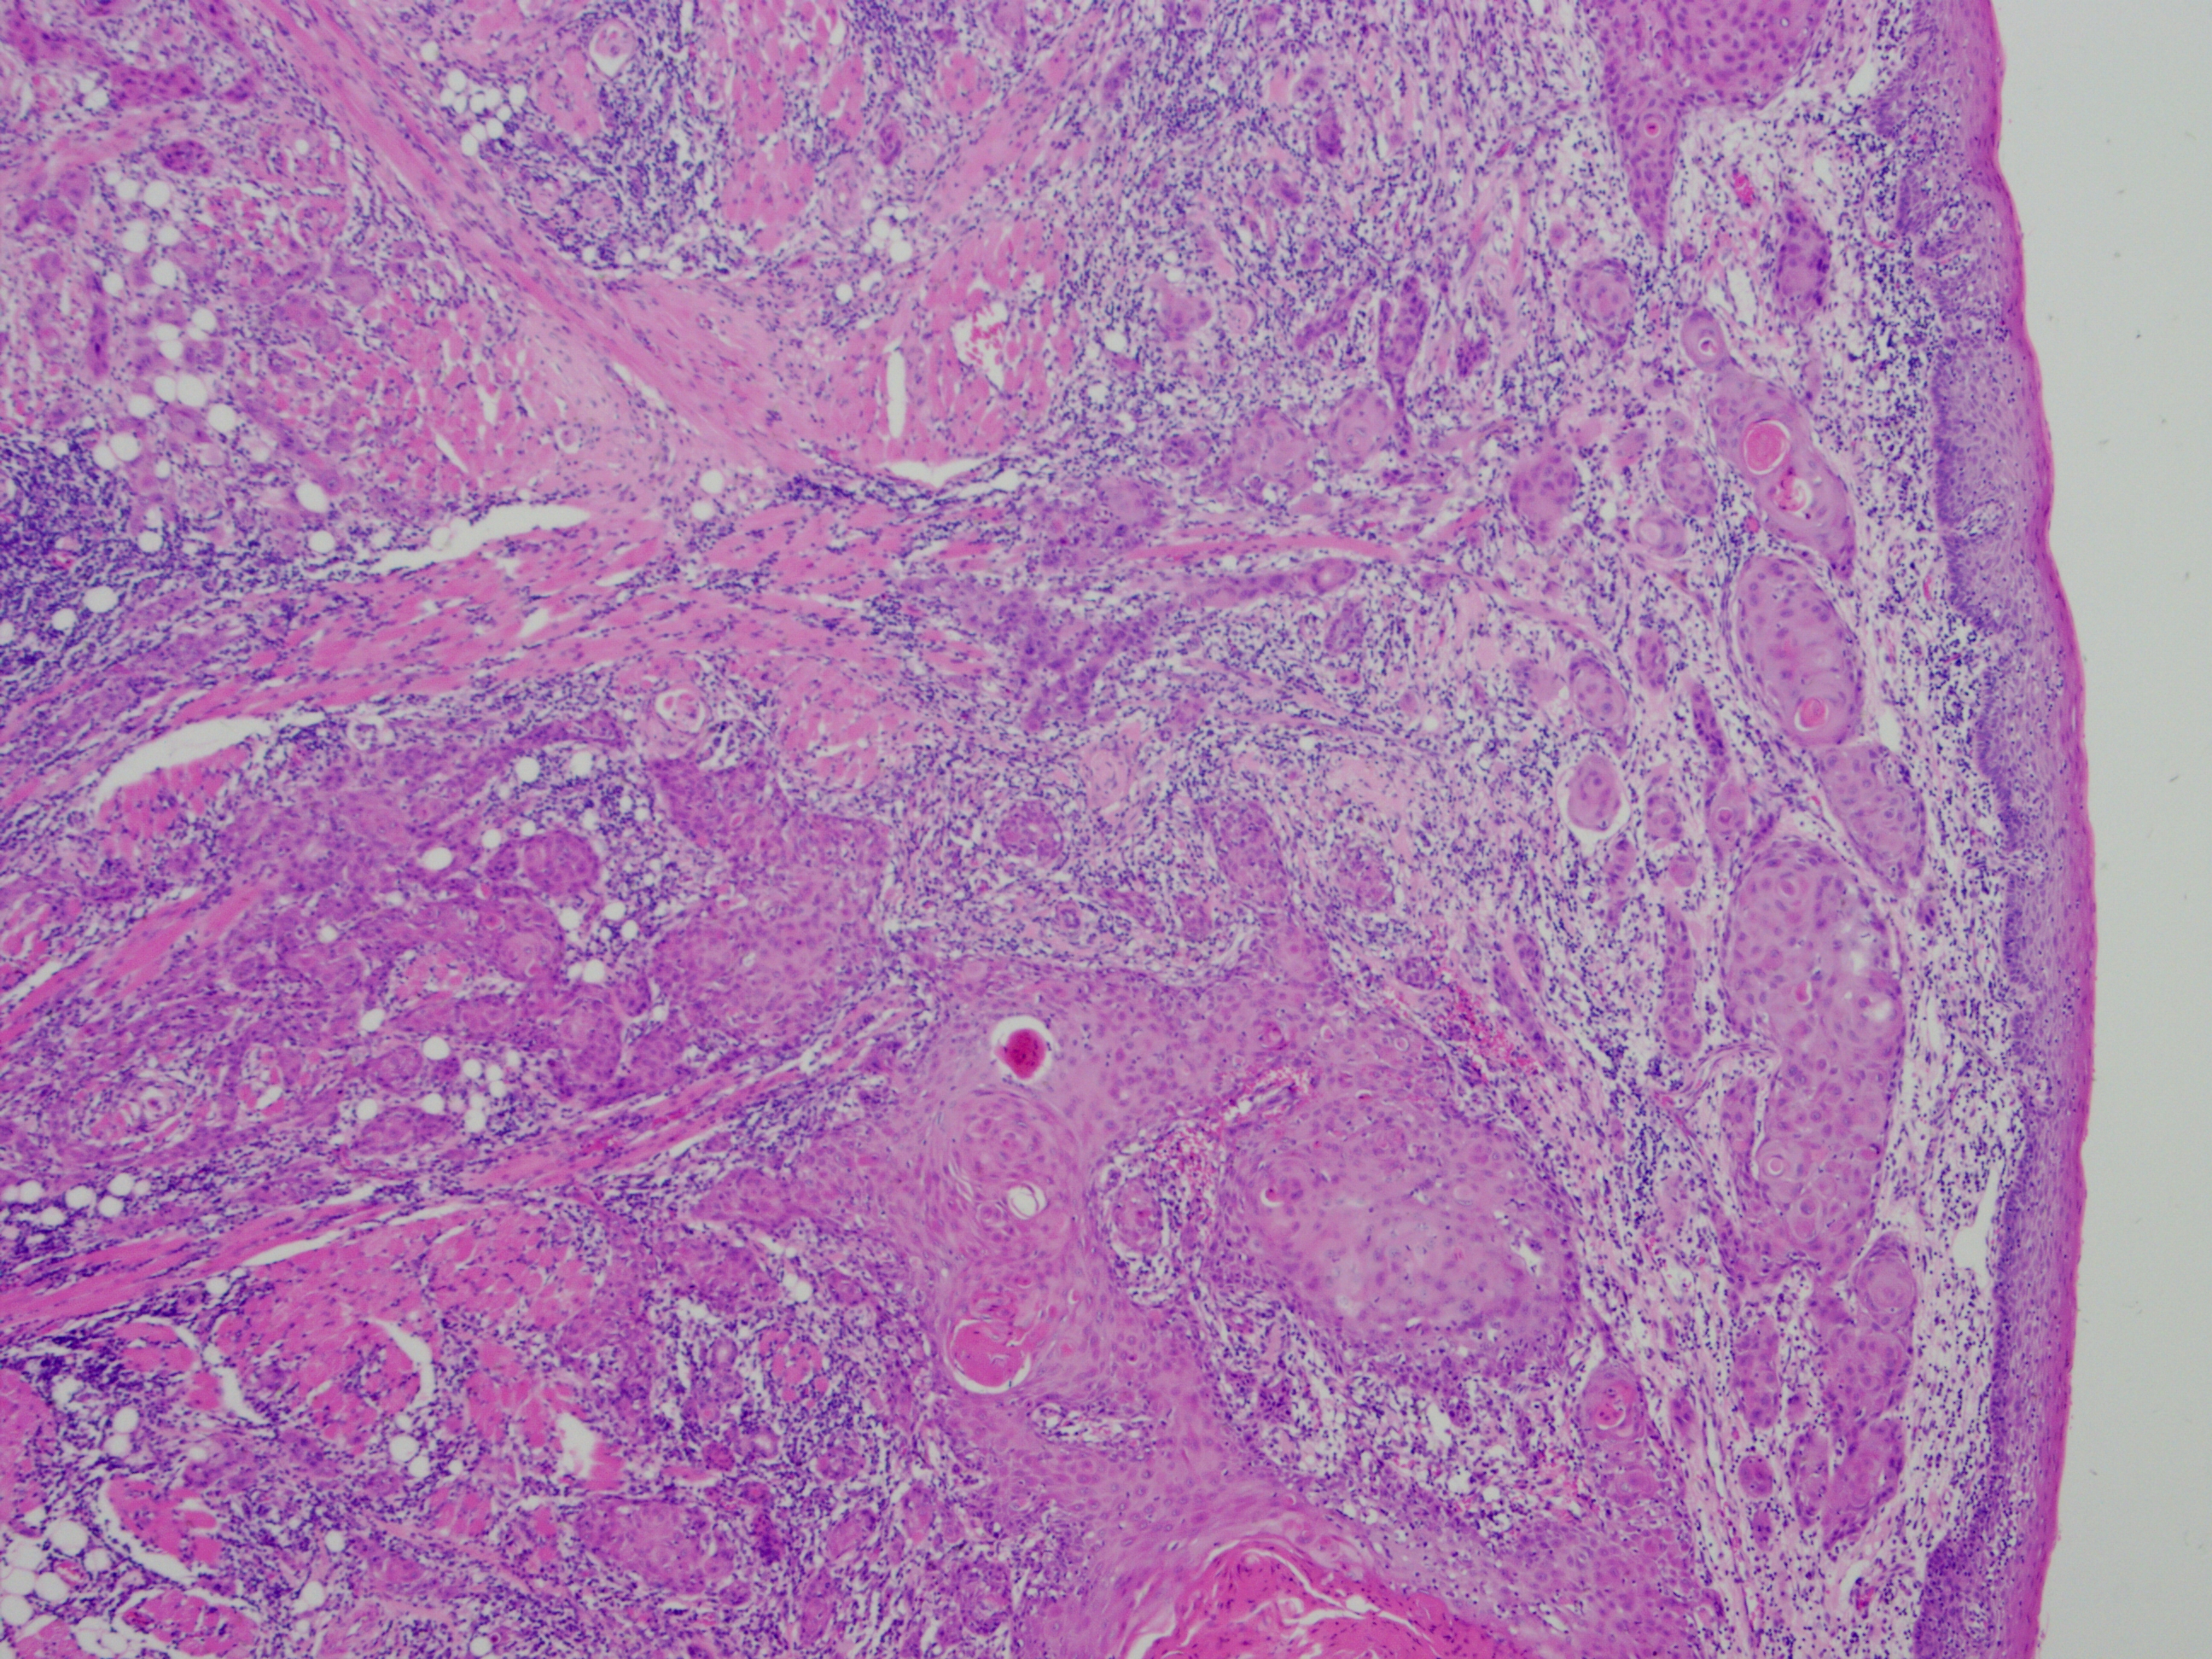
Above: original magnification ×40.
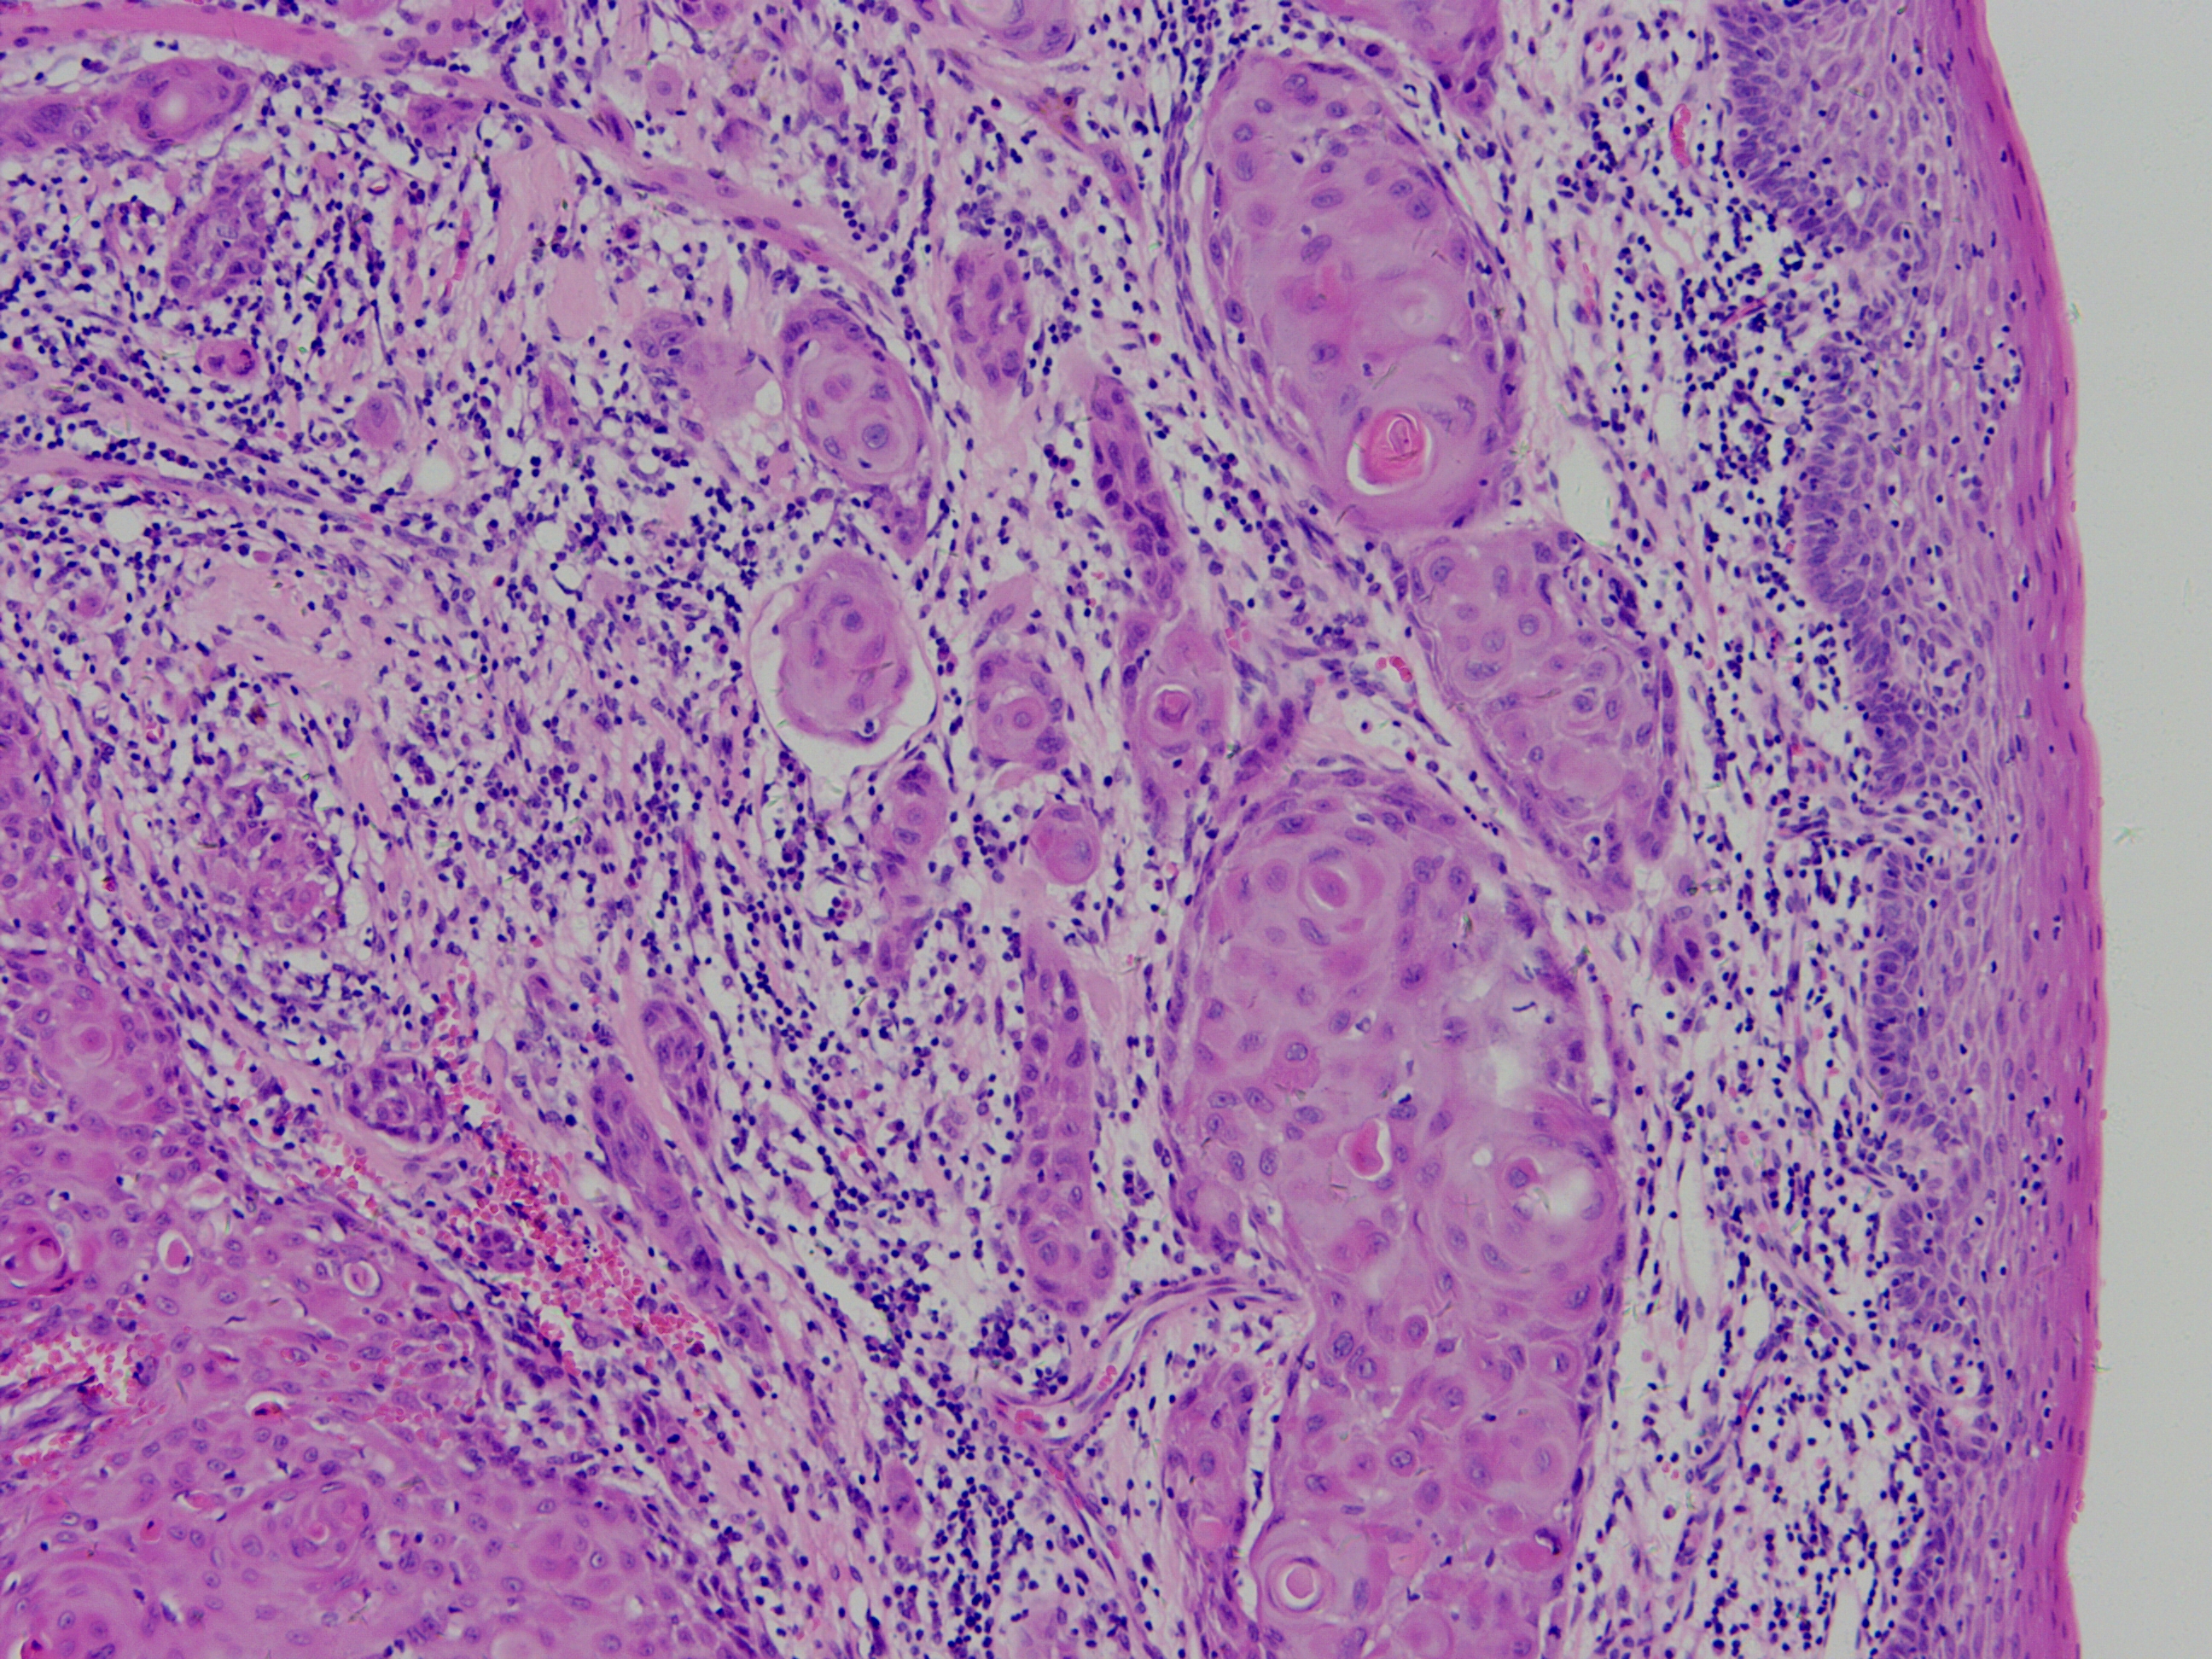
Above: original magnification ×100.
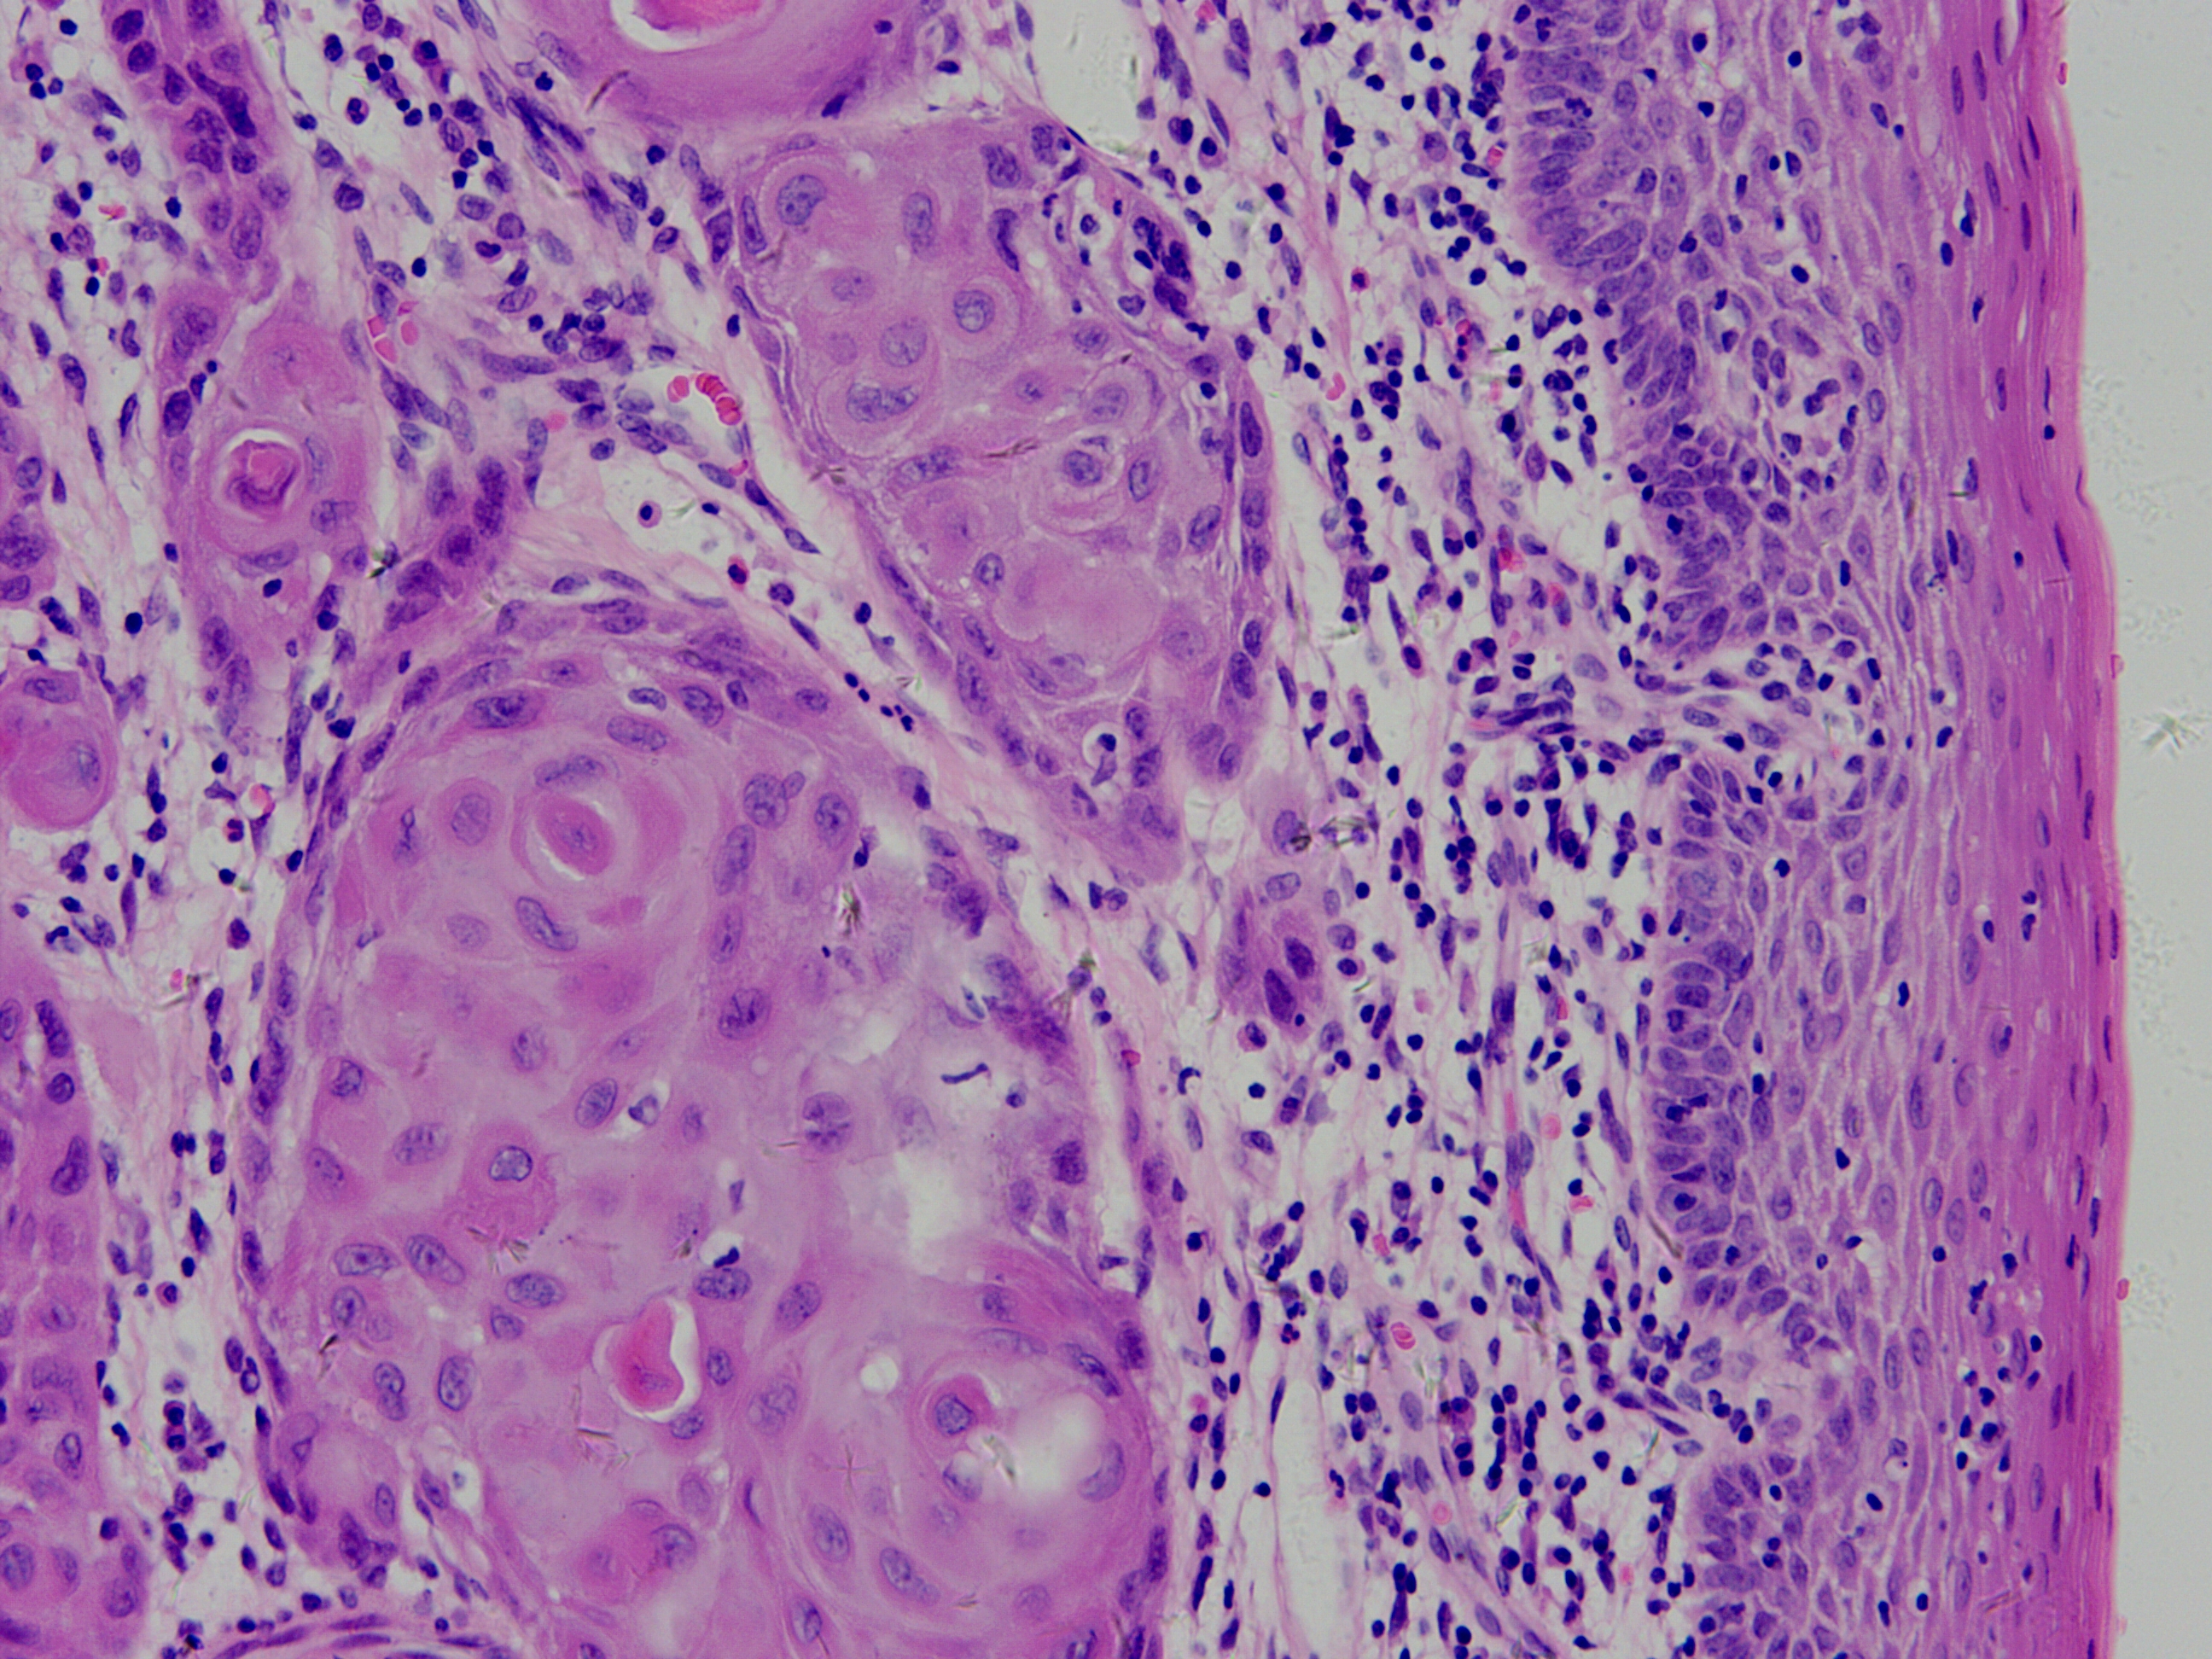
Above: original magnification ×200.
H&E-stained tissue from a patient who had surgery for a lesion of the tongue. The photos show the lesion.
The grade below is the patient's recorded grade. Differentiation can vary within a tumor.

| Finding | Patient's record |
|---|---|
| Diagnosis | oral squamous cell carcinoma |
| Tumor differentiation | well differentiated |